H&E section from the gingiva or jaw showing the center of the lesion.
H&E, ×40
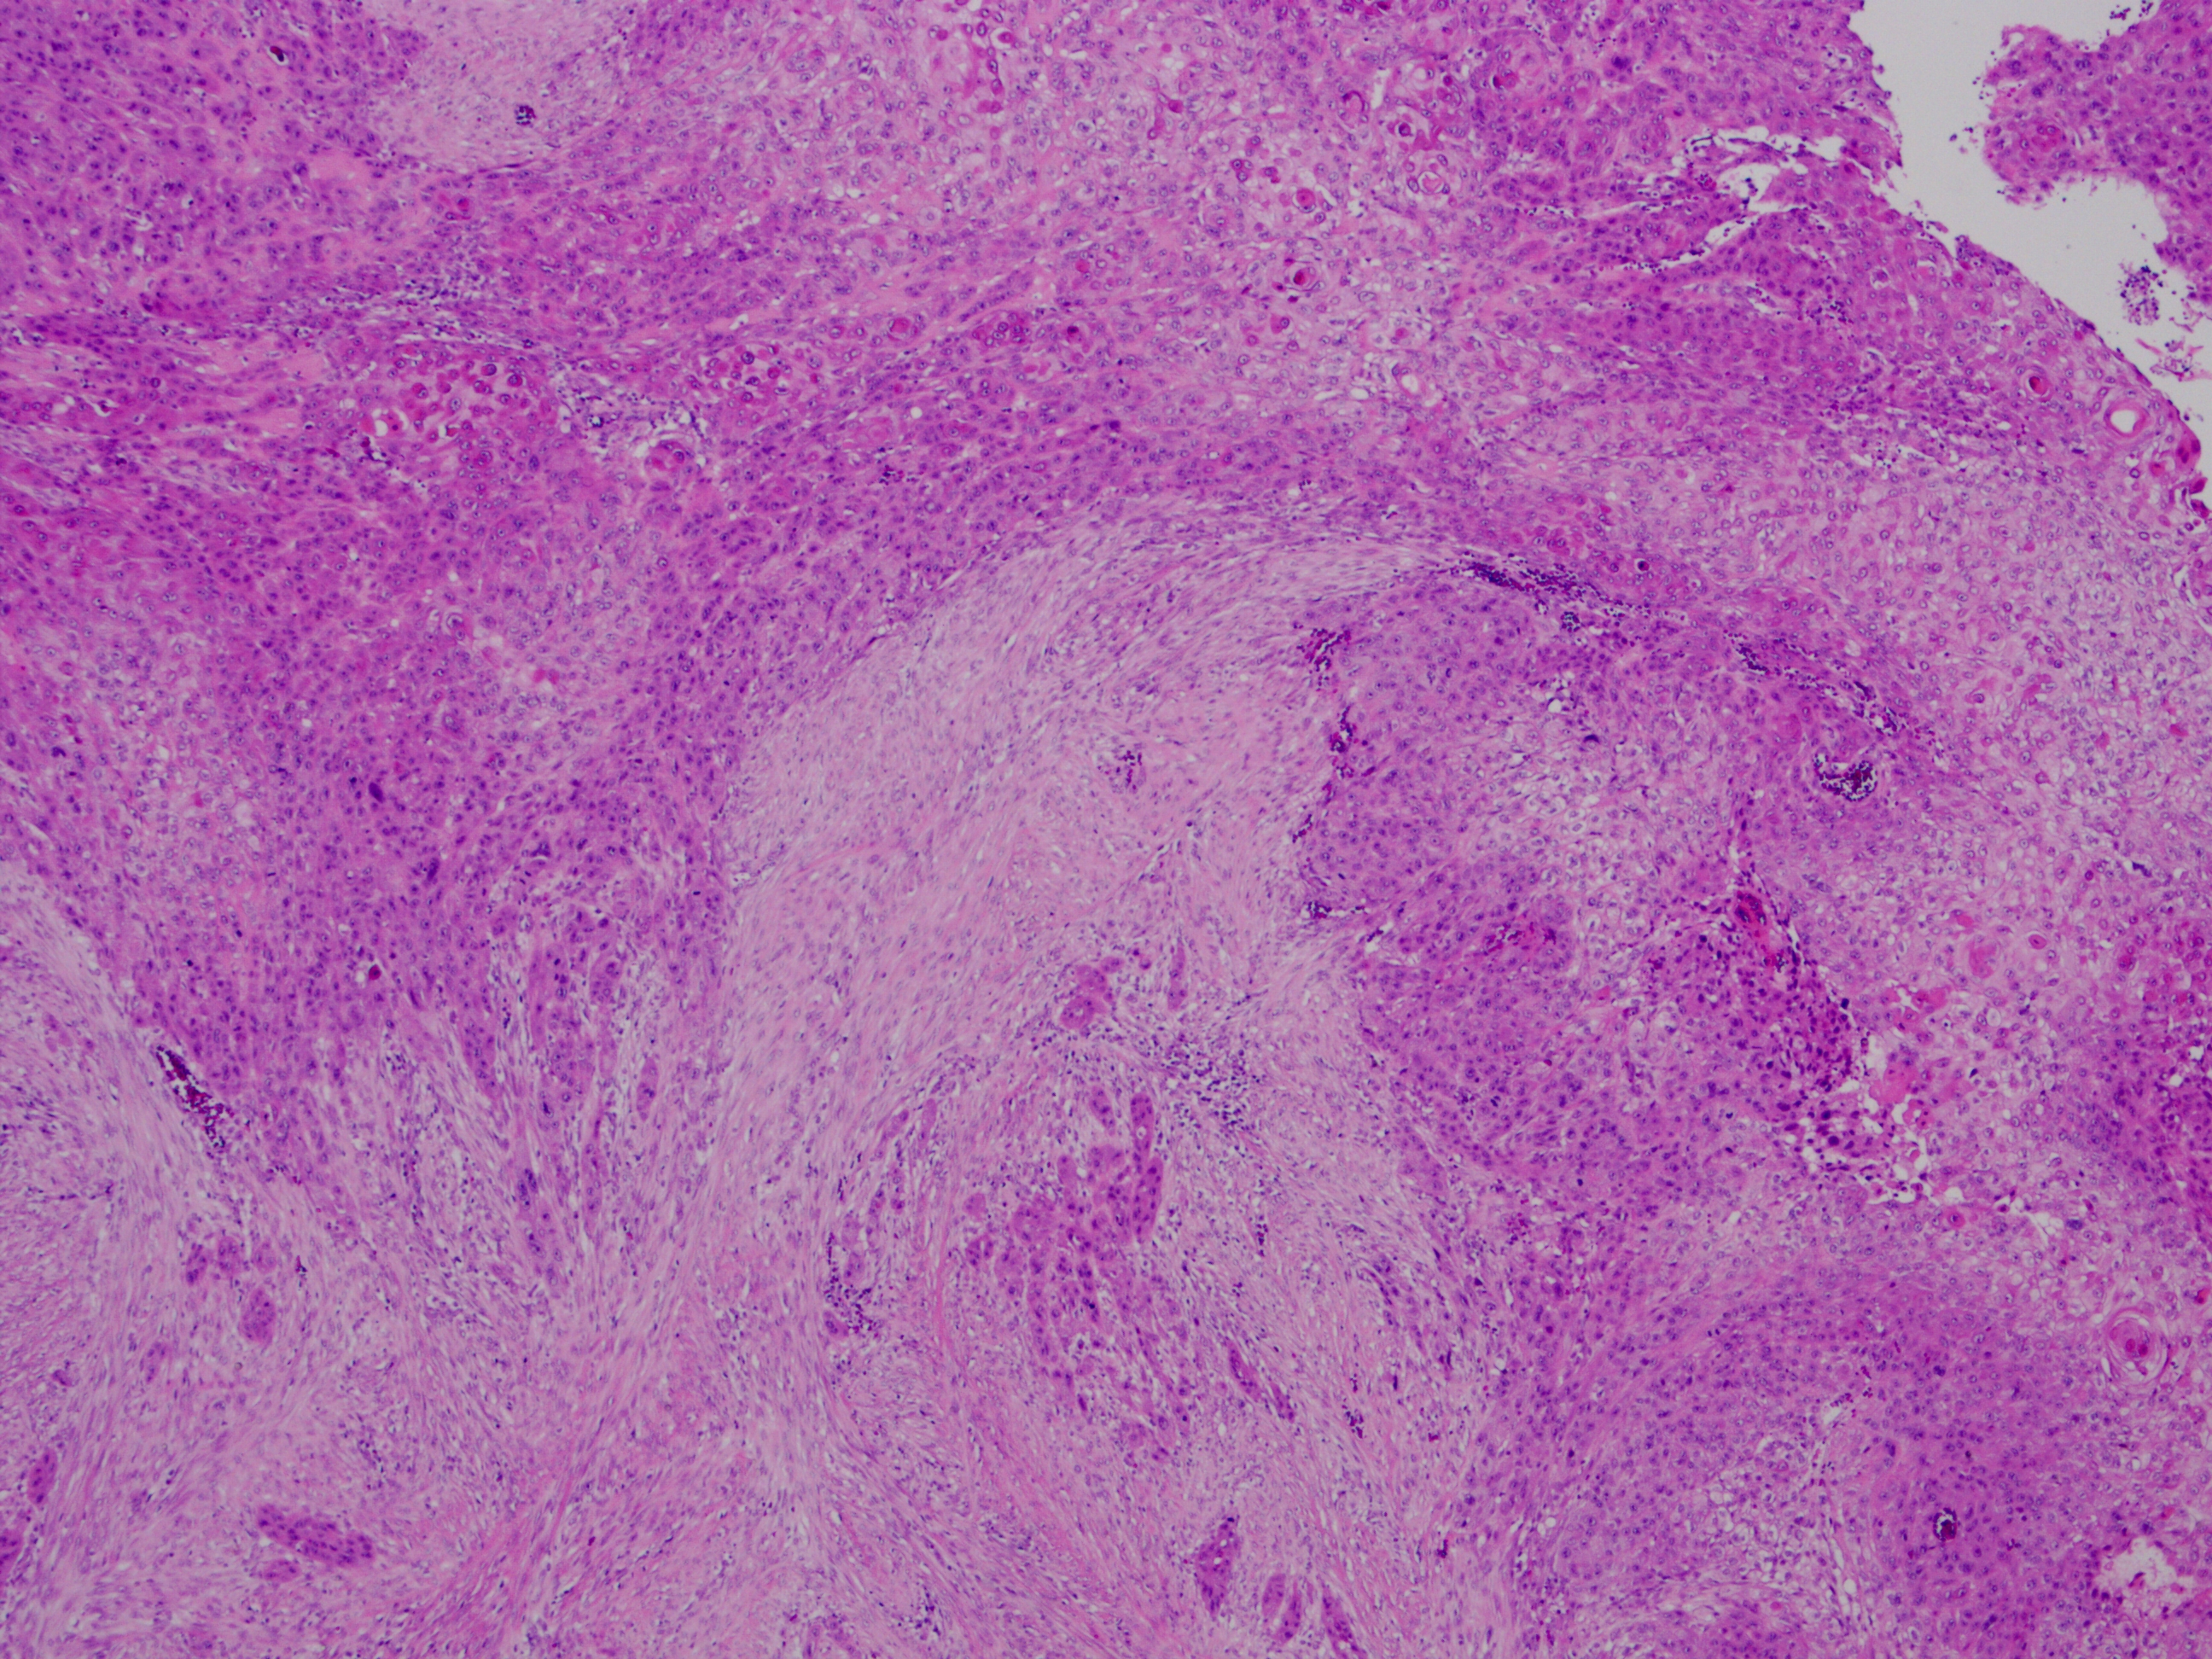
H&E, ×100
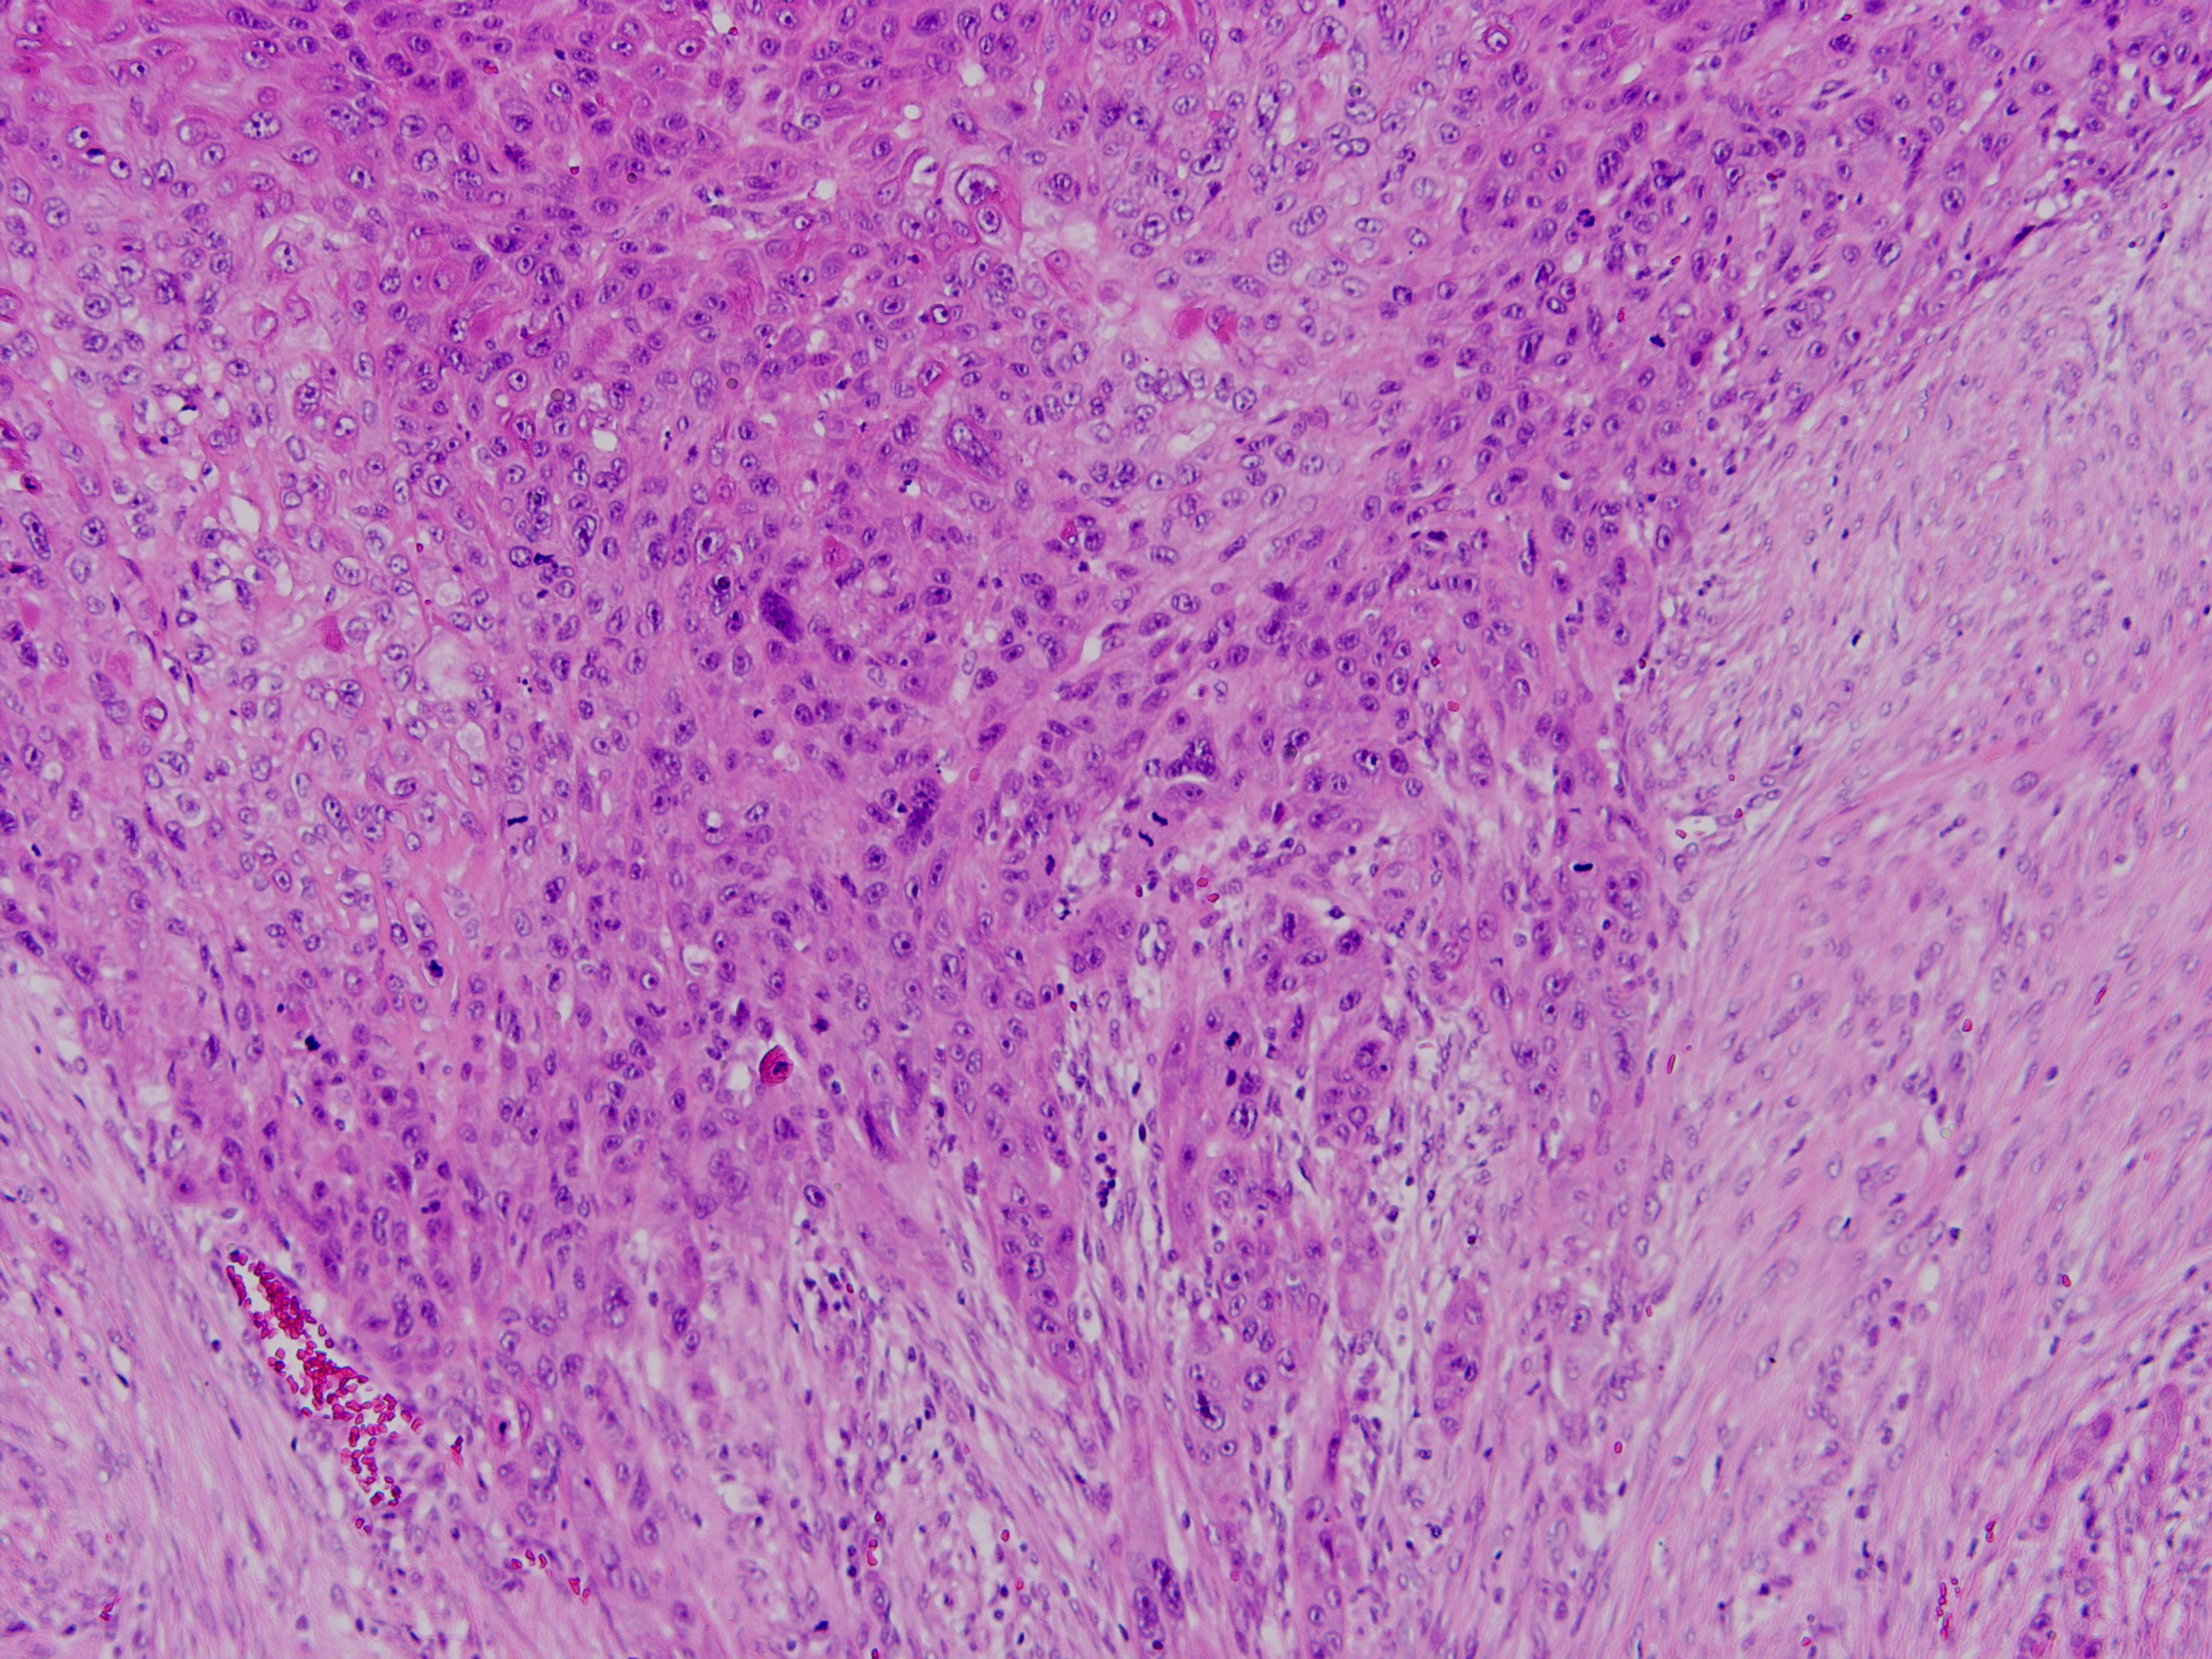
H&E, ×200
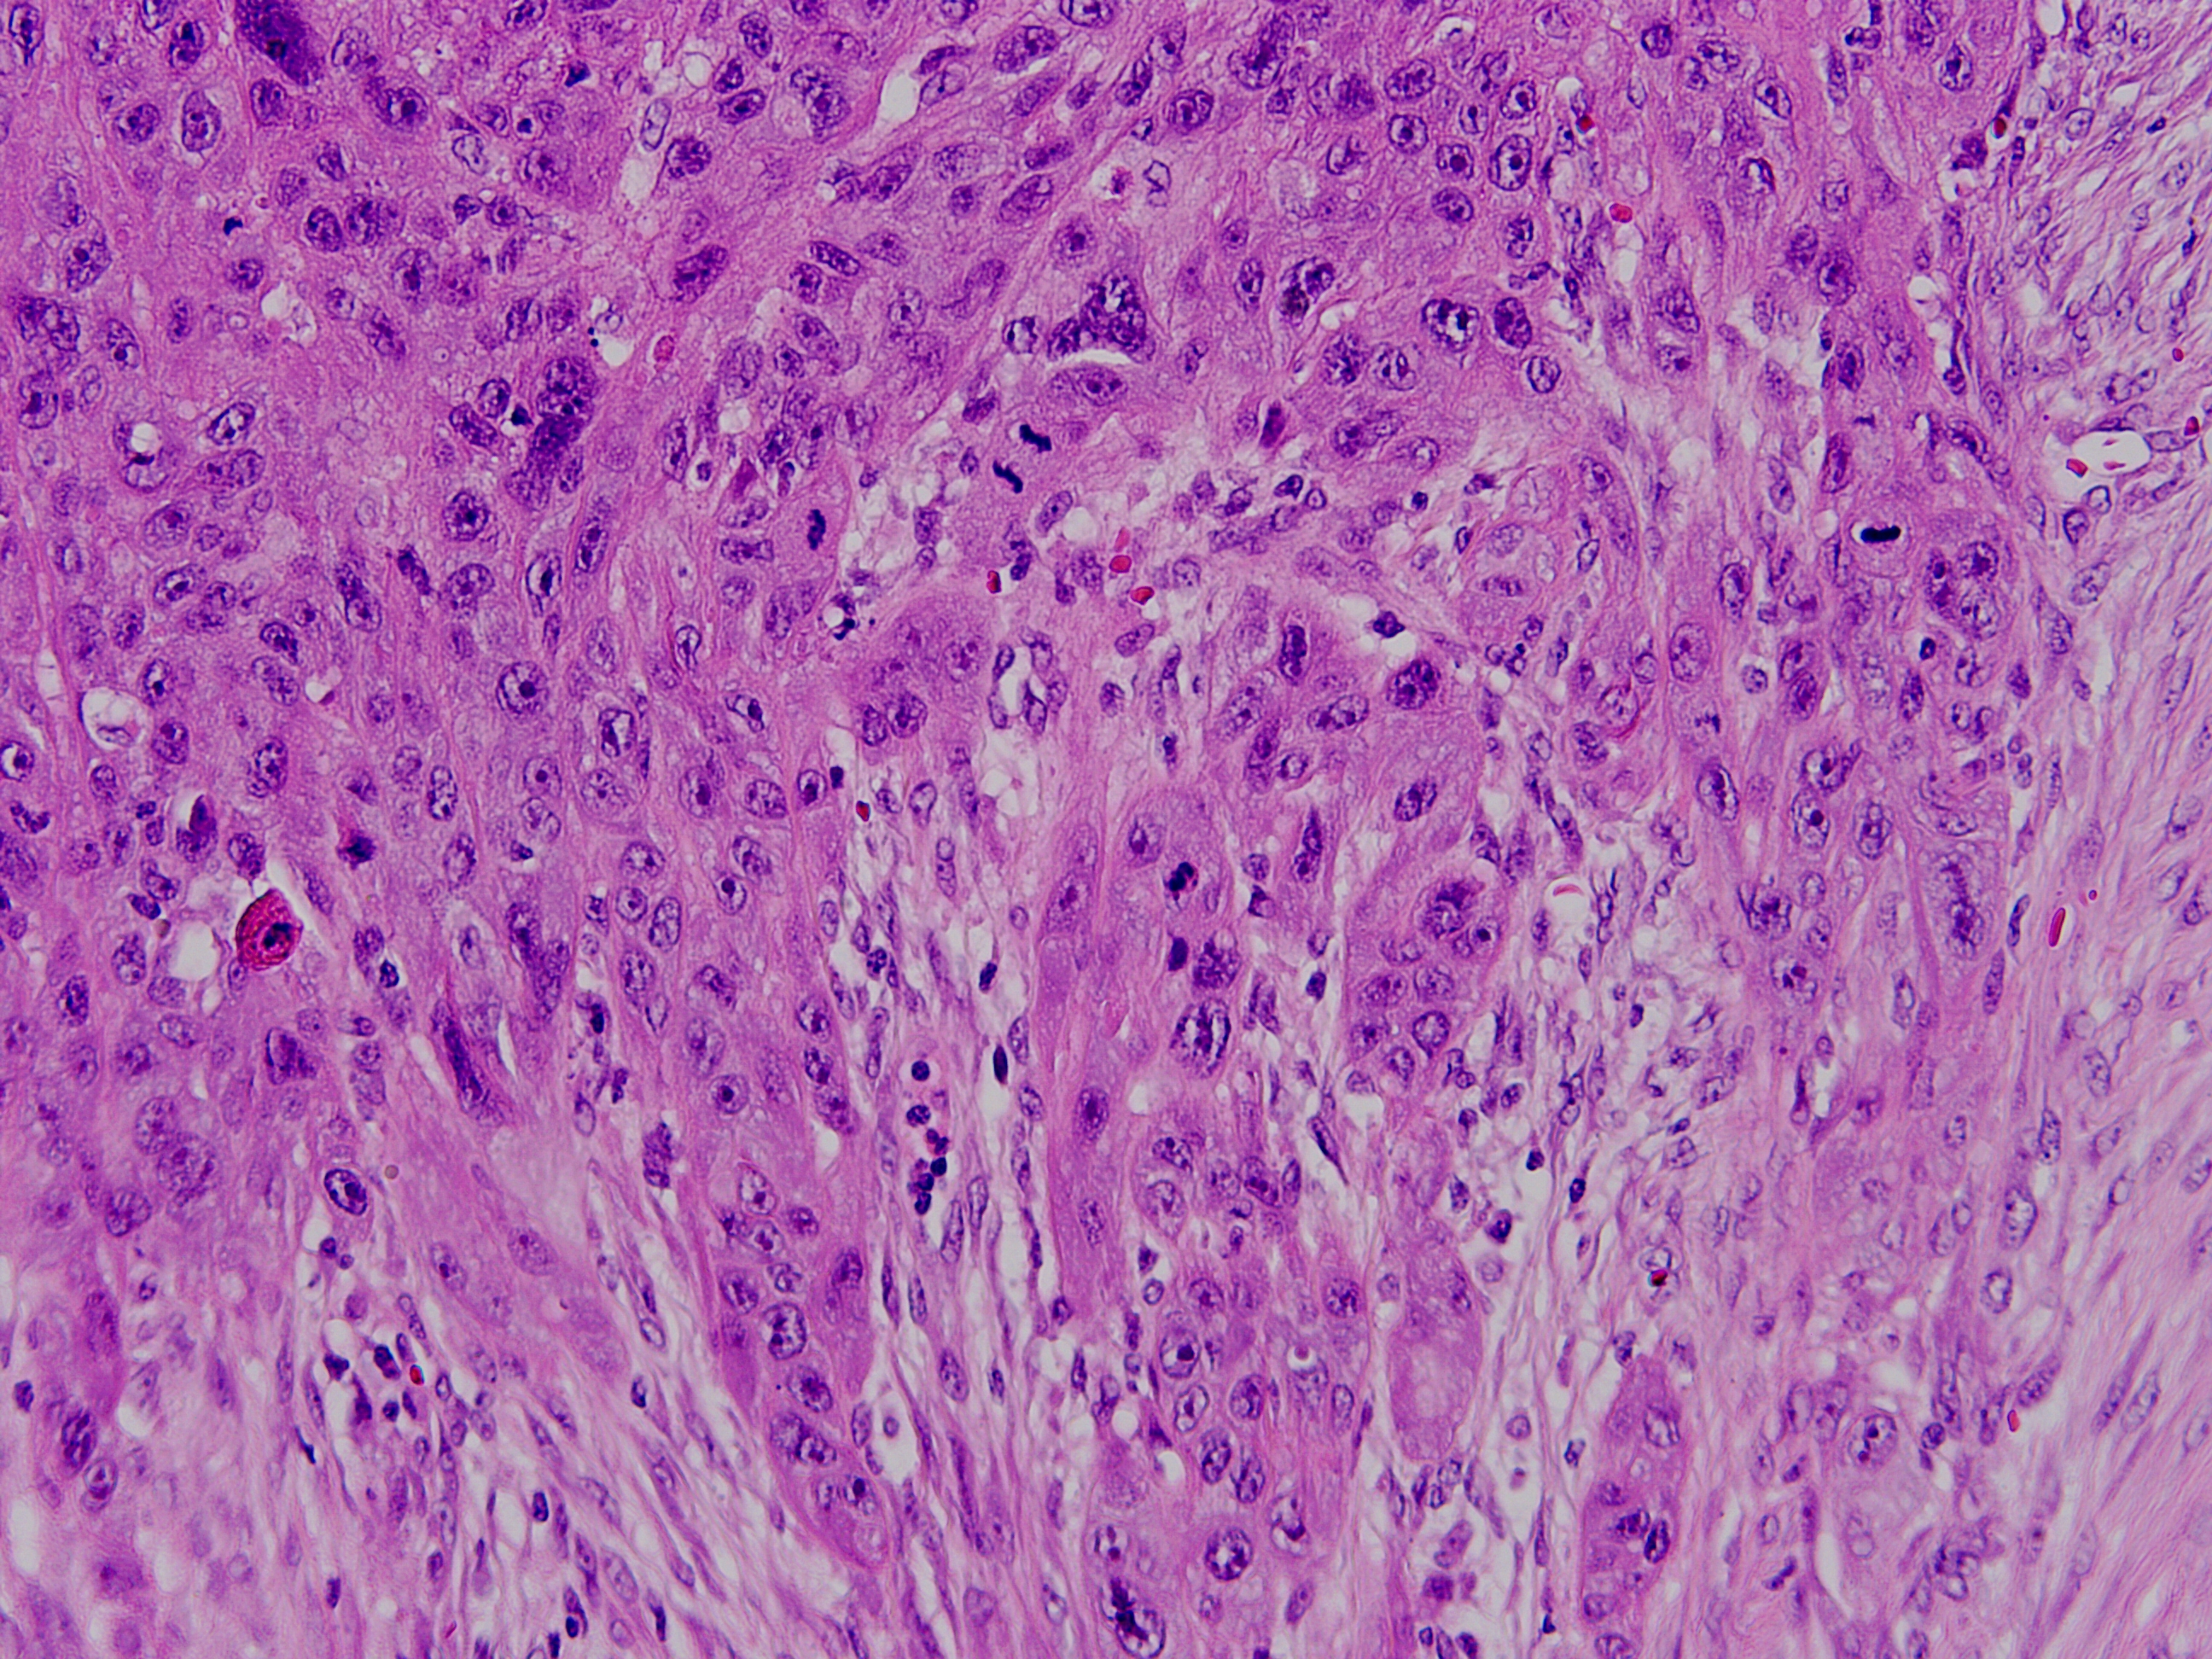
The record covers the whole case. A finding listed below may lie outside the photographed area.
Diagnosis: squamous cell carcinoma
Differentiation: moderately differentiated
Perineural invasion (PNI): noted
Vascular invasion: not noted
Regional lymph node metastasis: noted
Surgical margin: clear of tumor